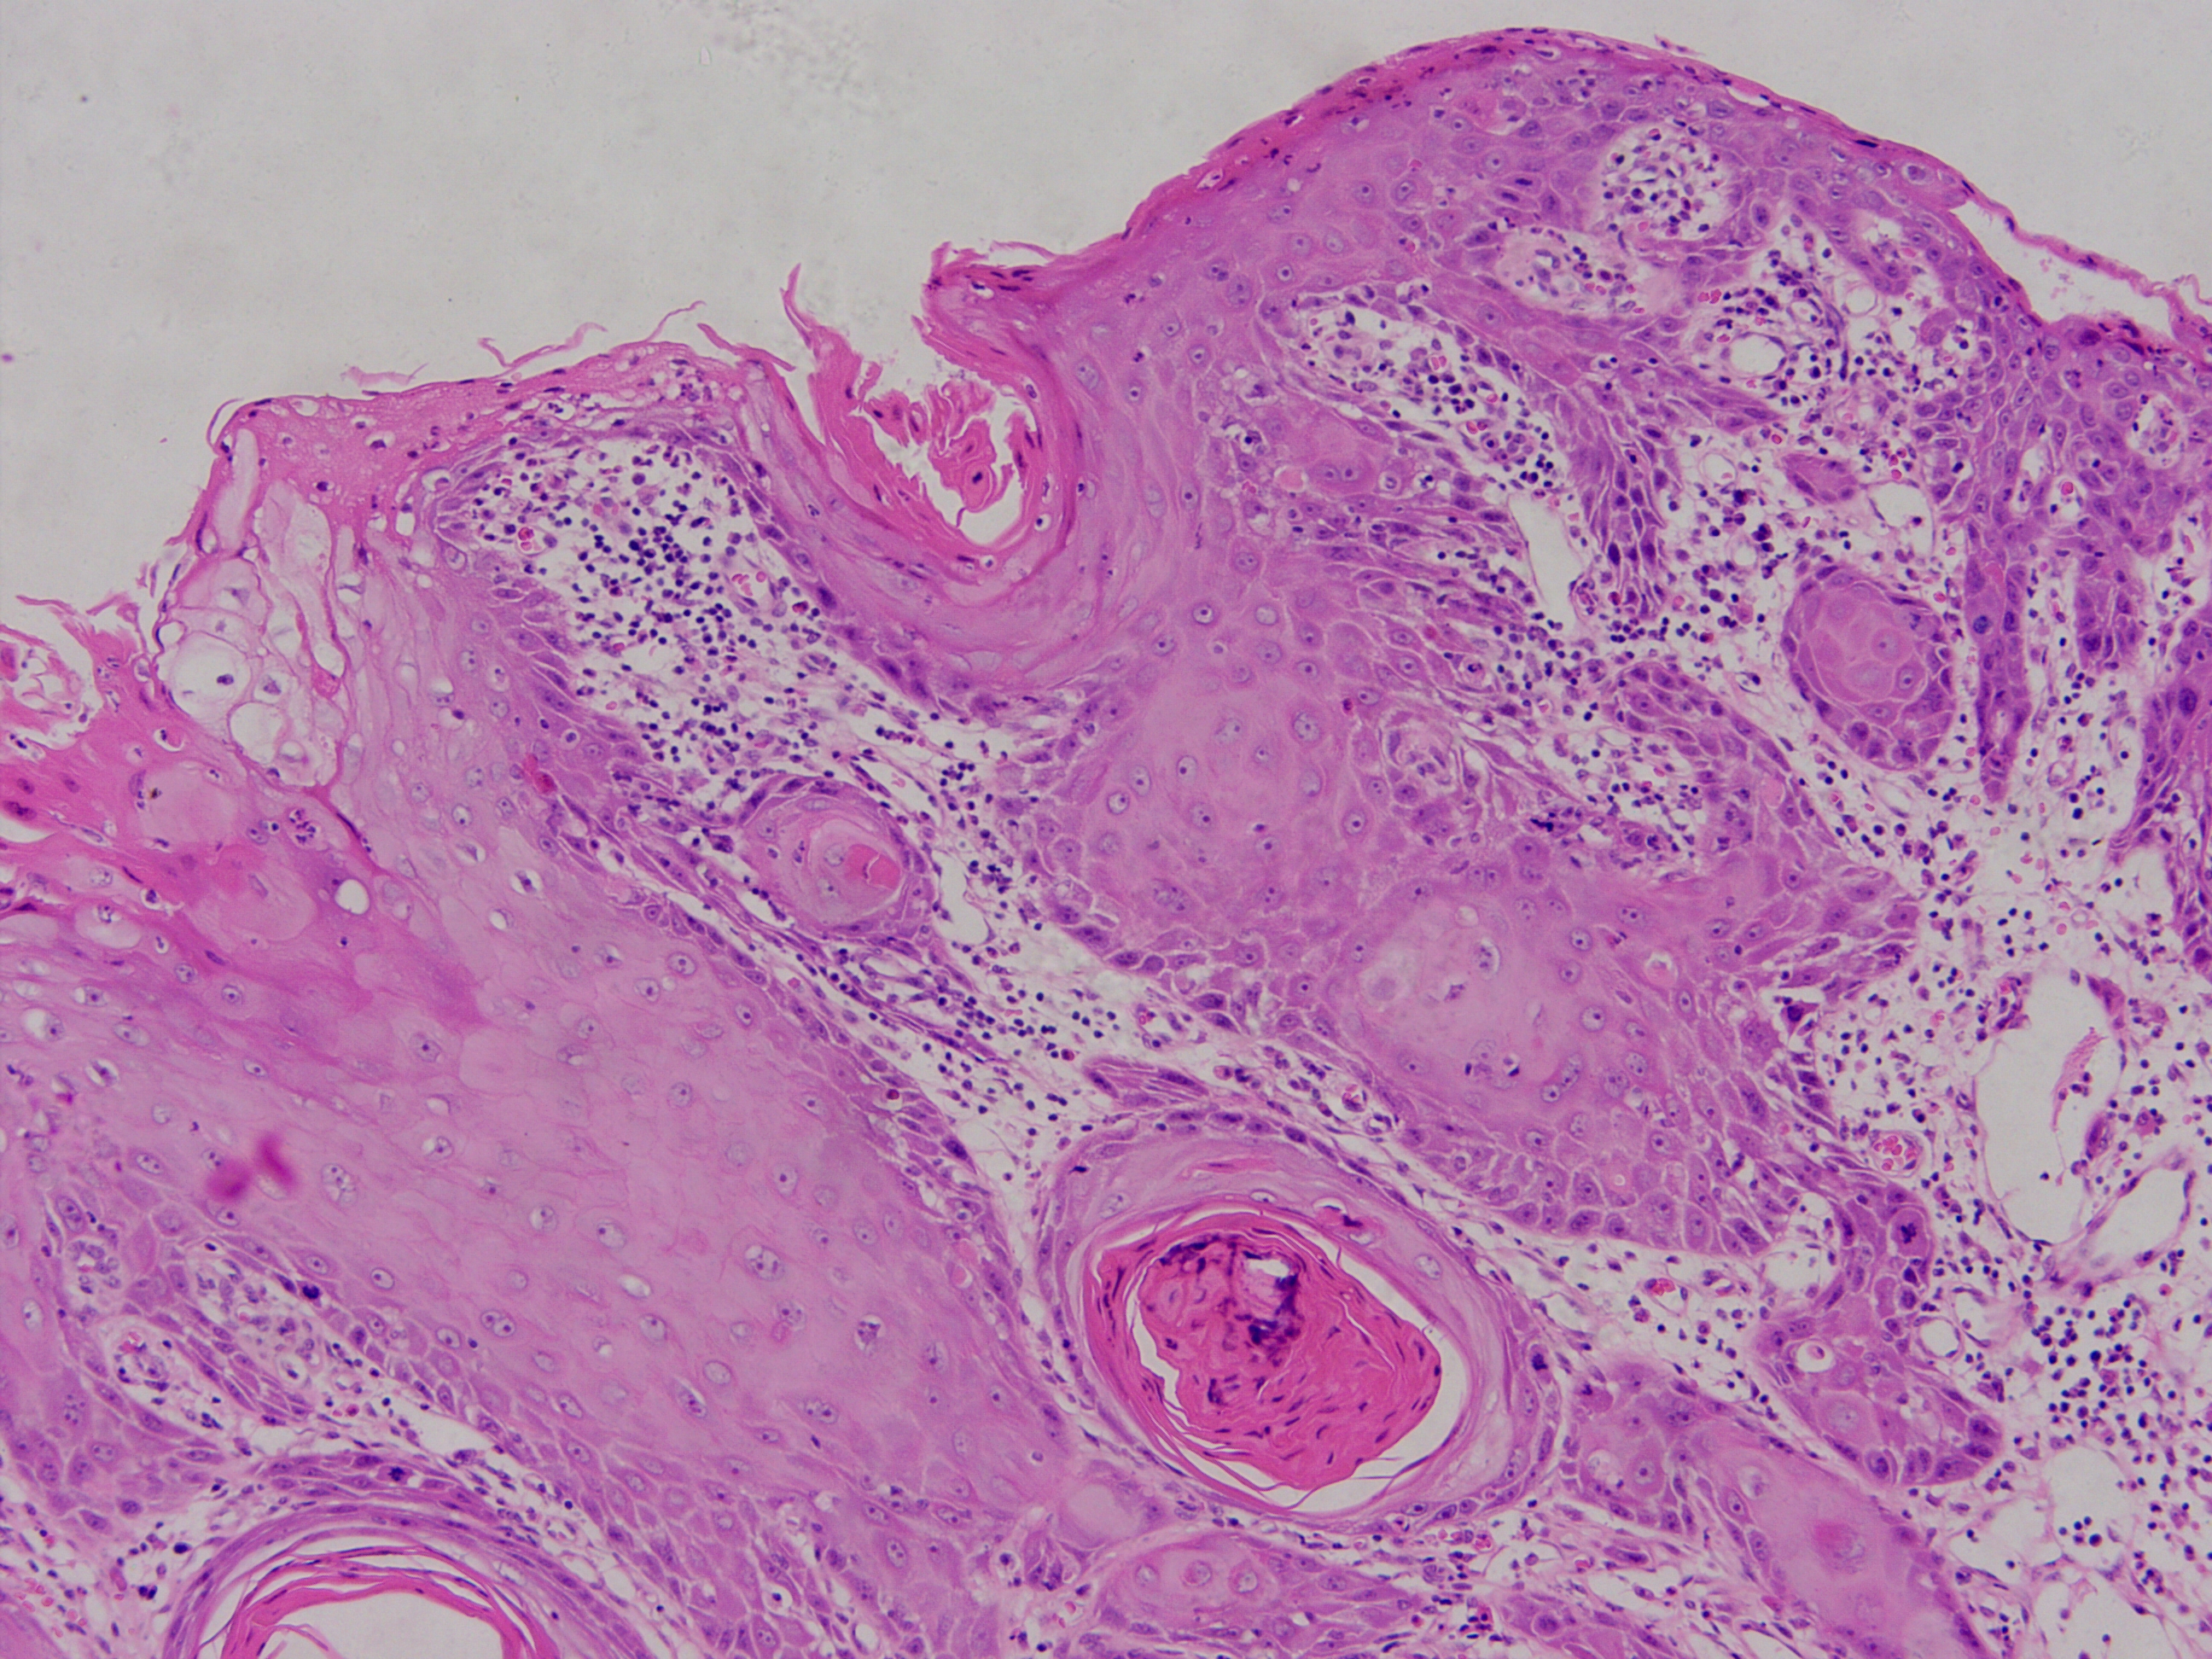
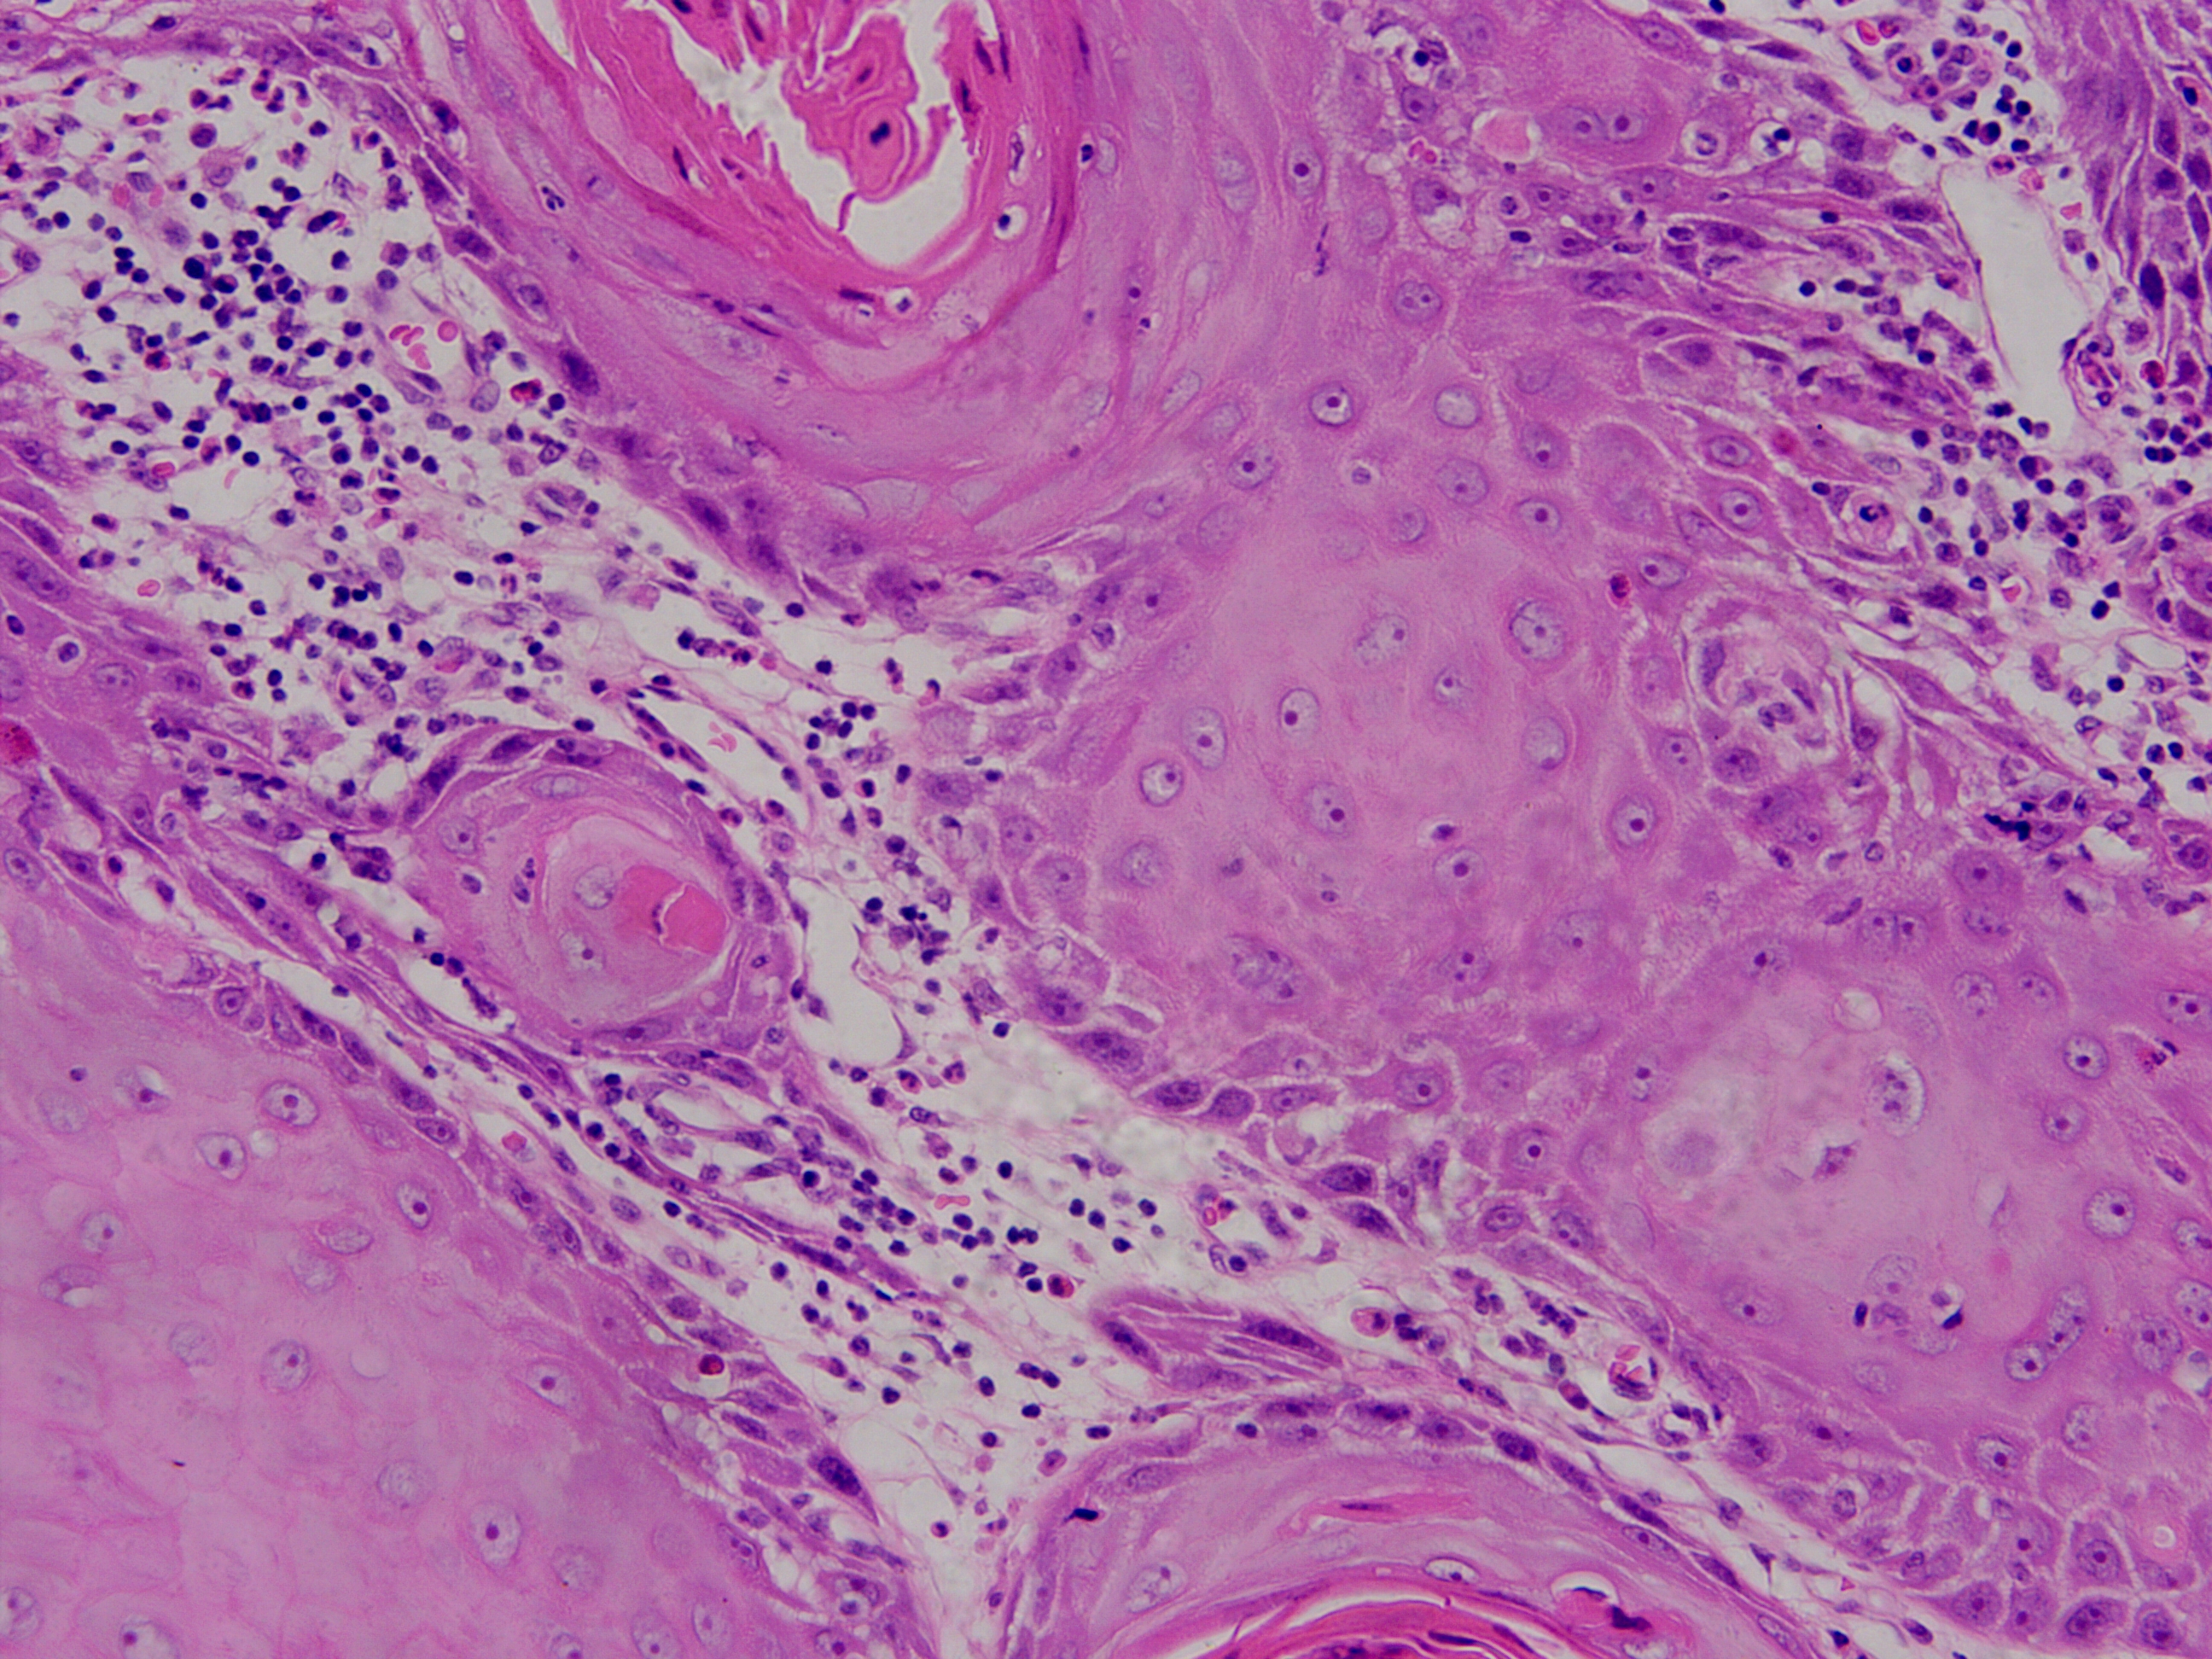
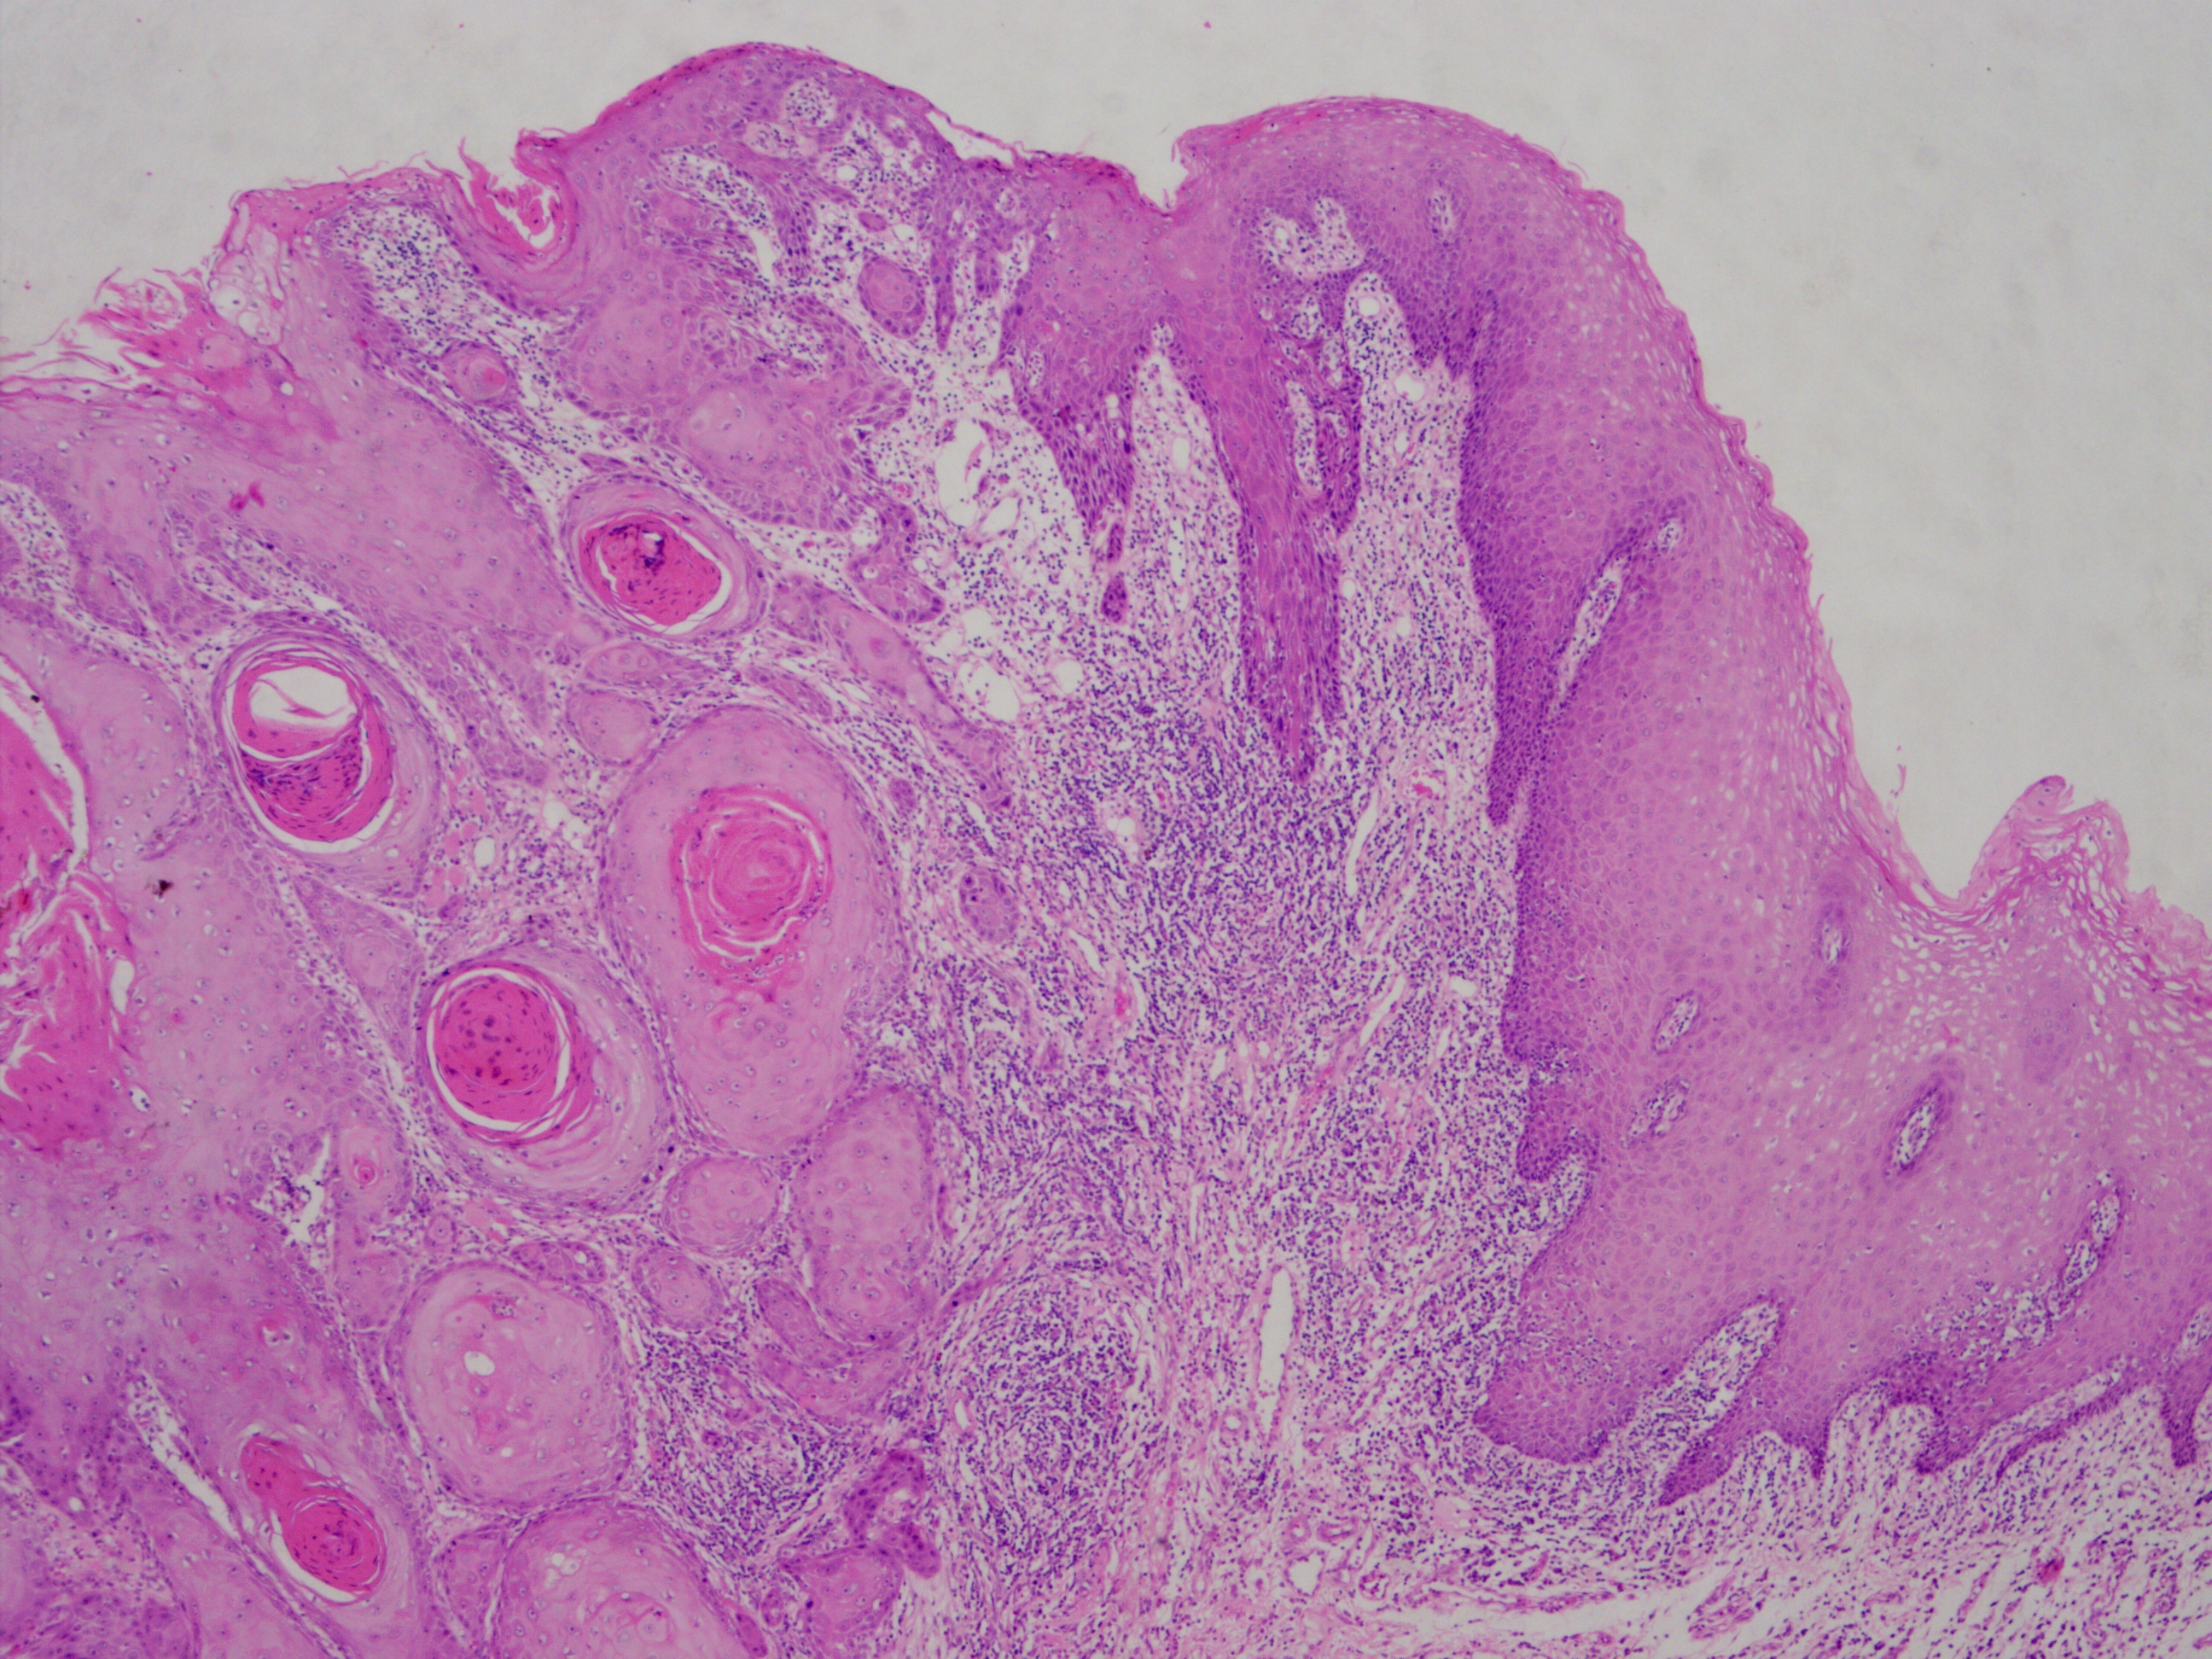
Light microscopy, hematoxylin and eosin stain, tissue from the inner cheek. In view is the tumor at total magnifications of 100×, 200× and 40×, in that order.
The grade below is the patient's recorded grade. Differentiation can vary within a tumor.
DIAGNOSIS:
Well differentiated oral squamous cell carcinoma.